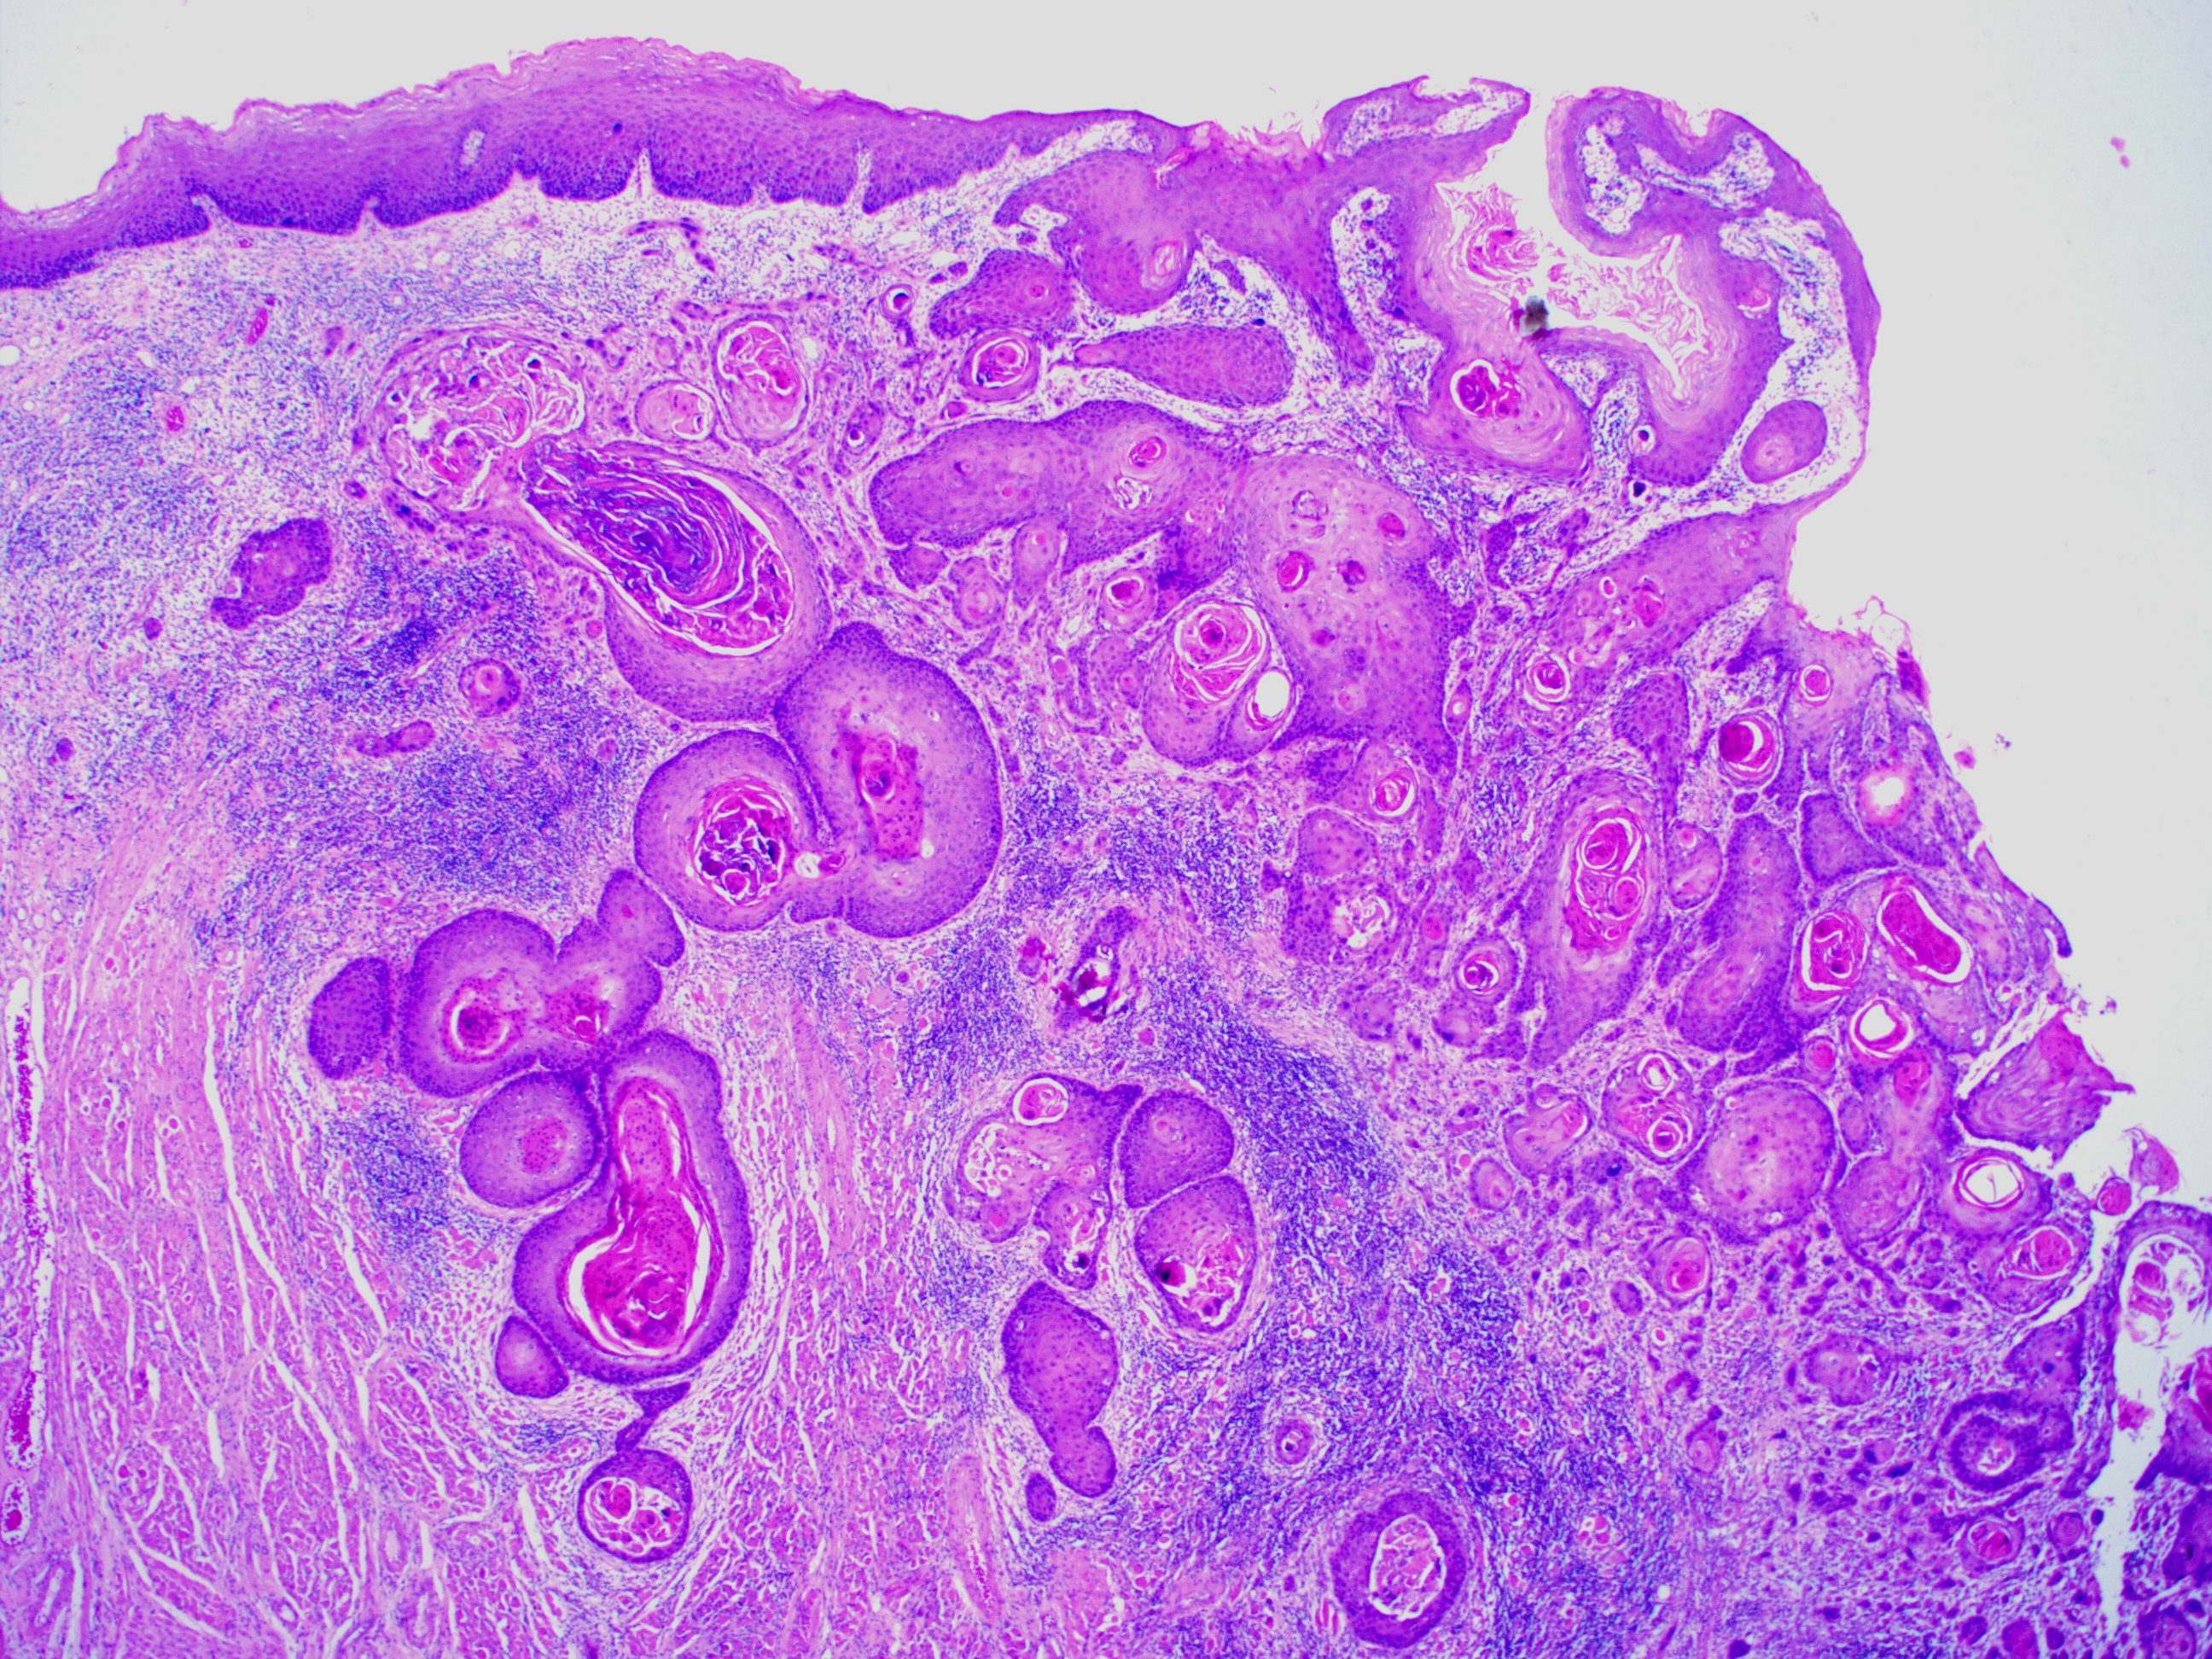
(H&E, ×20)
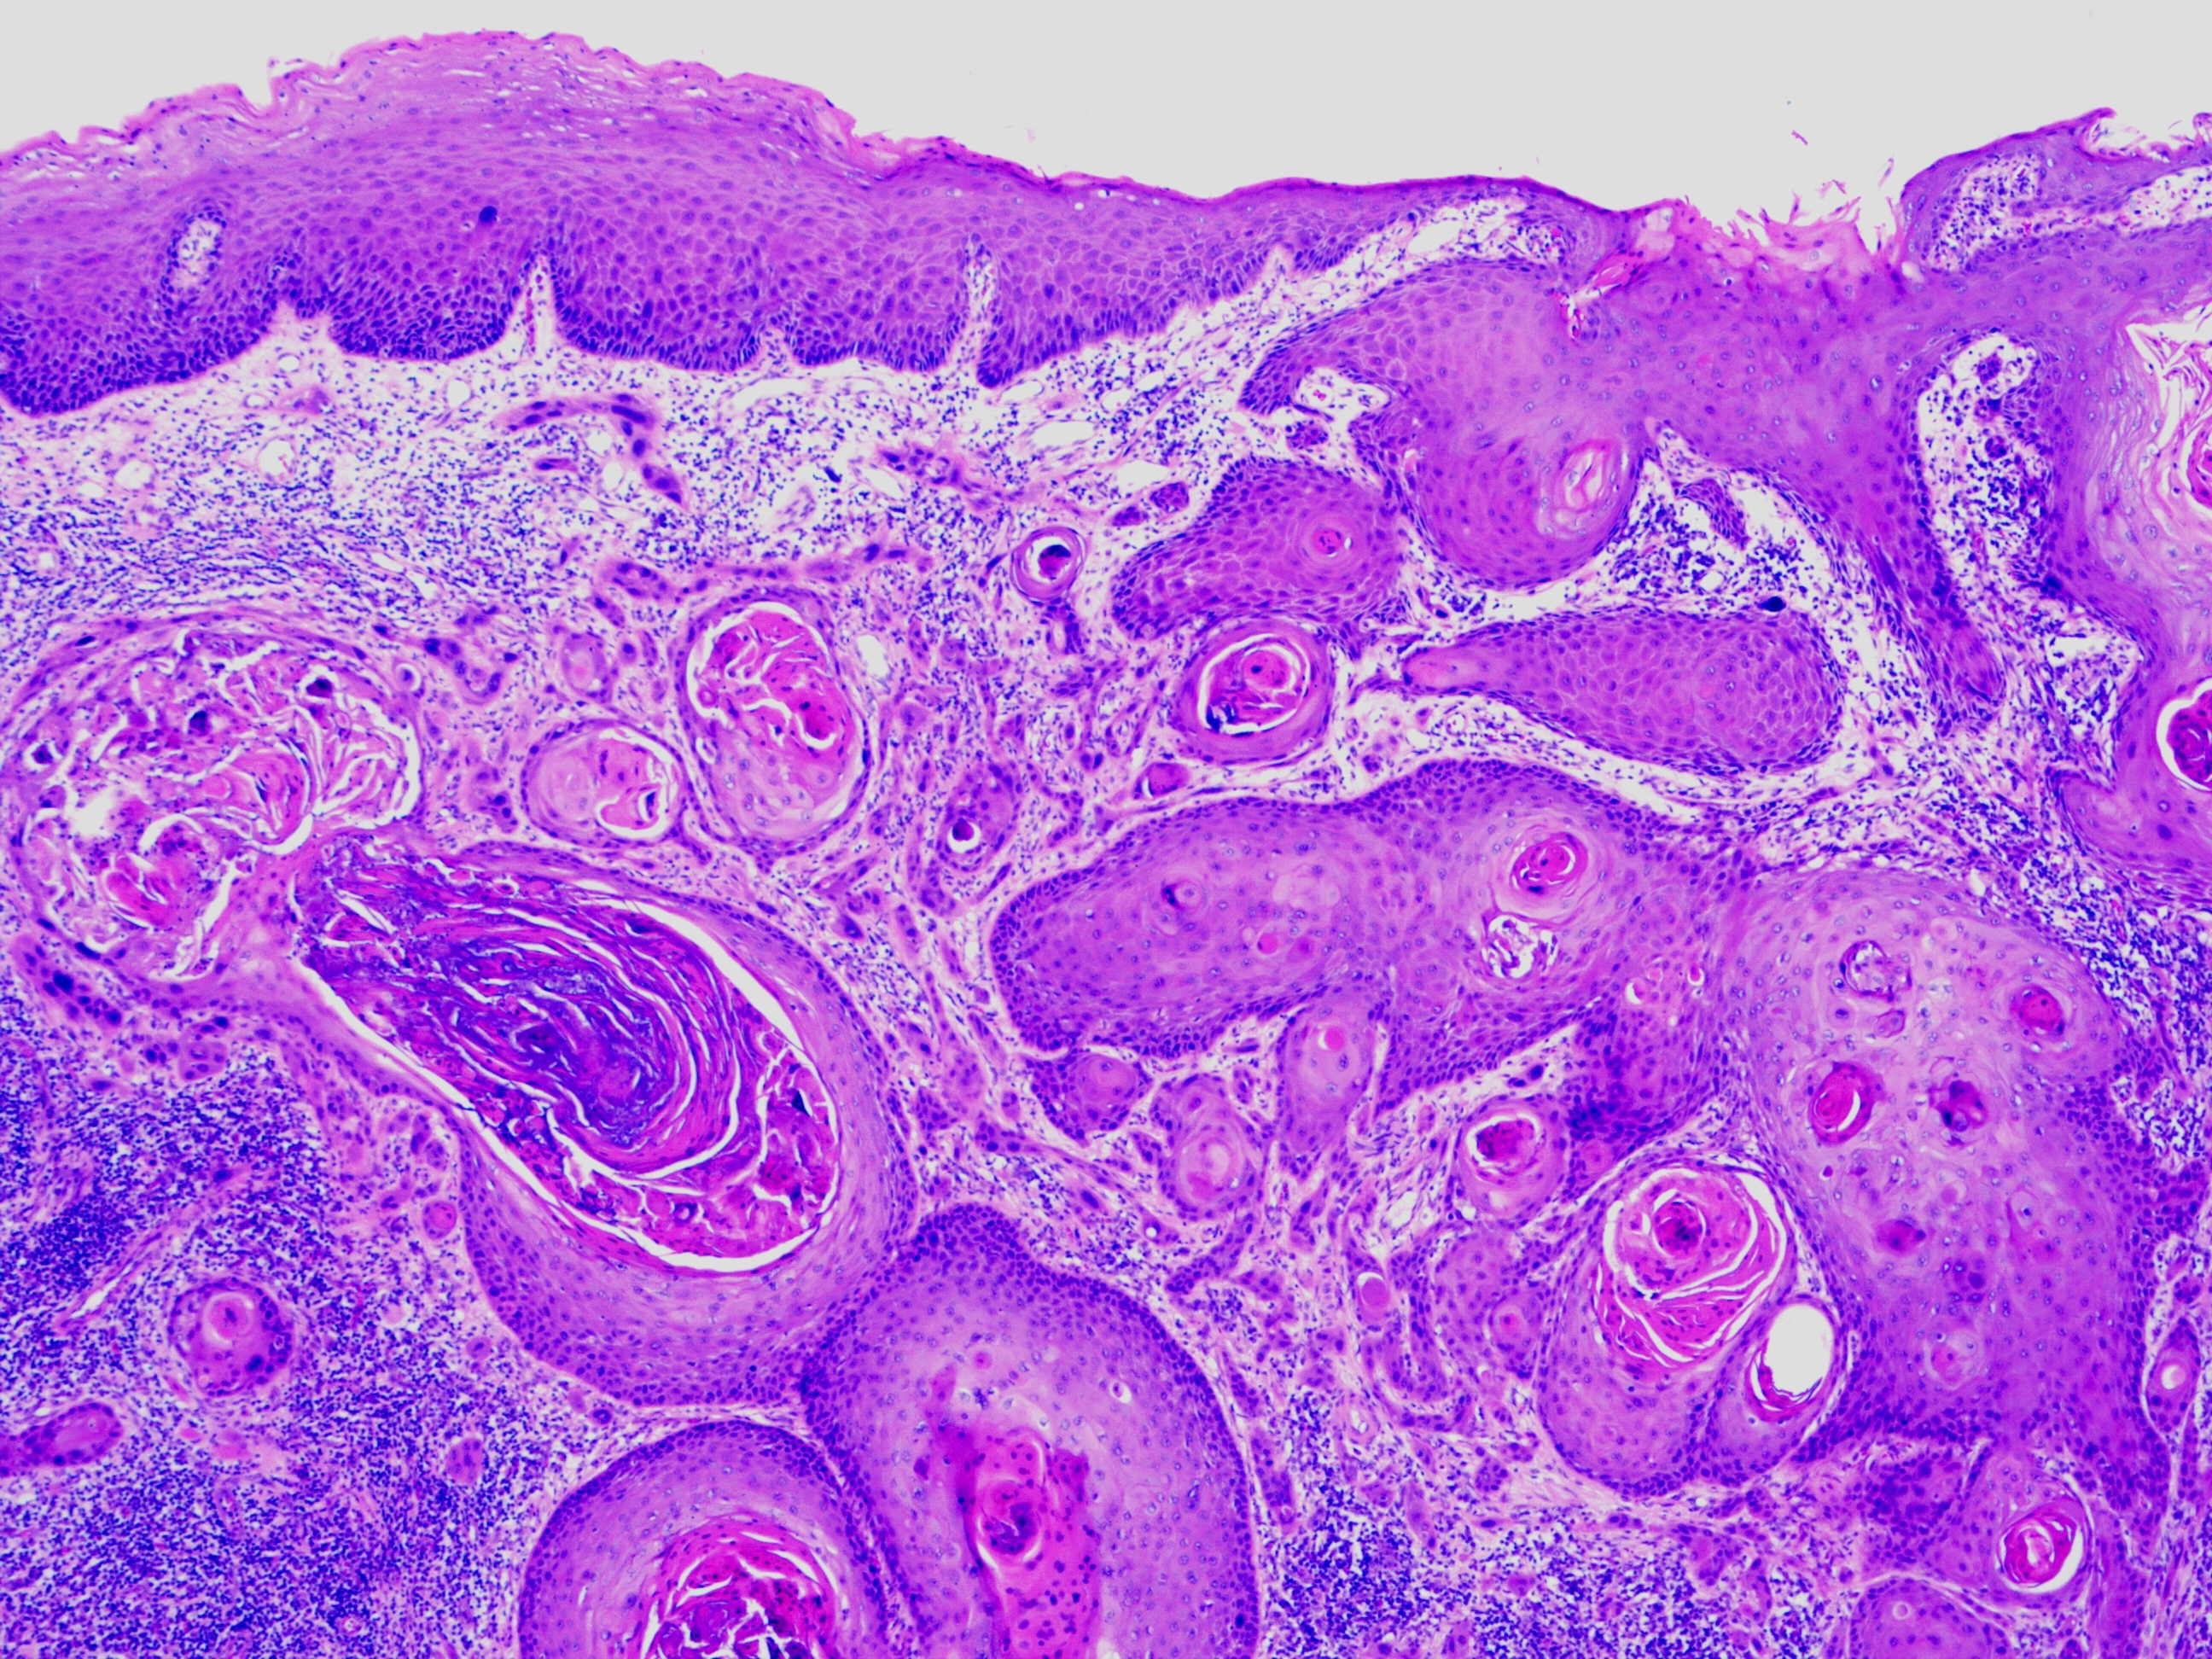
(H&E, ×40)
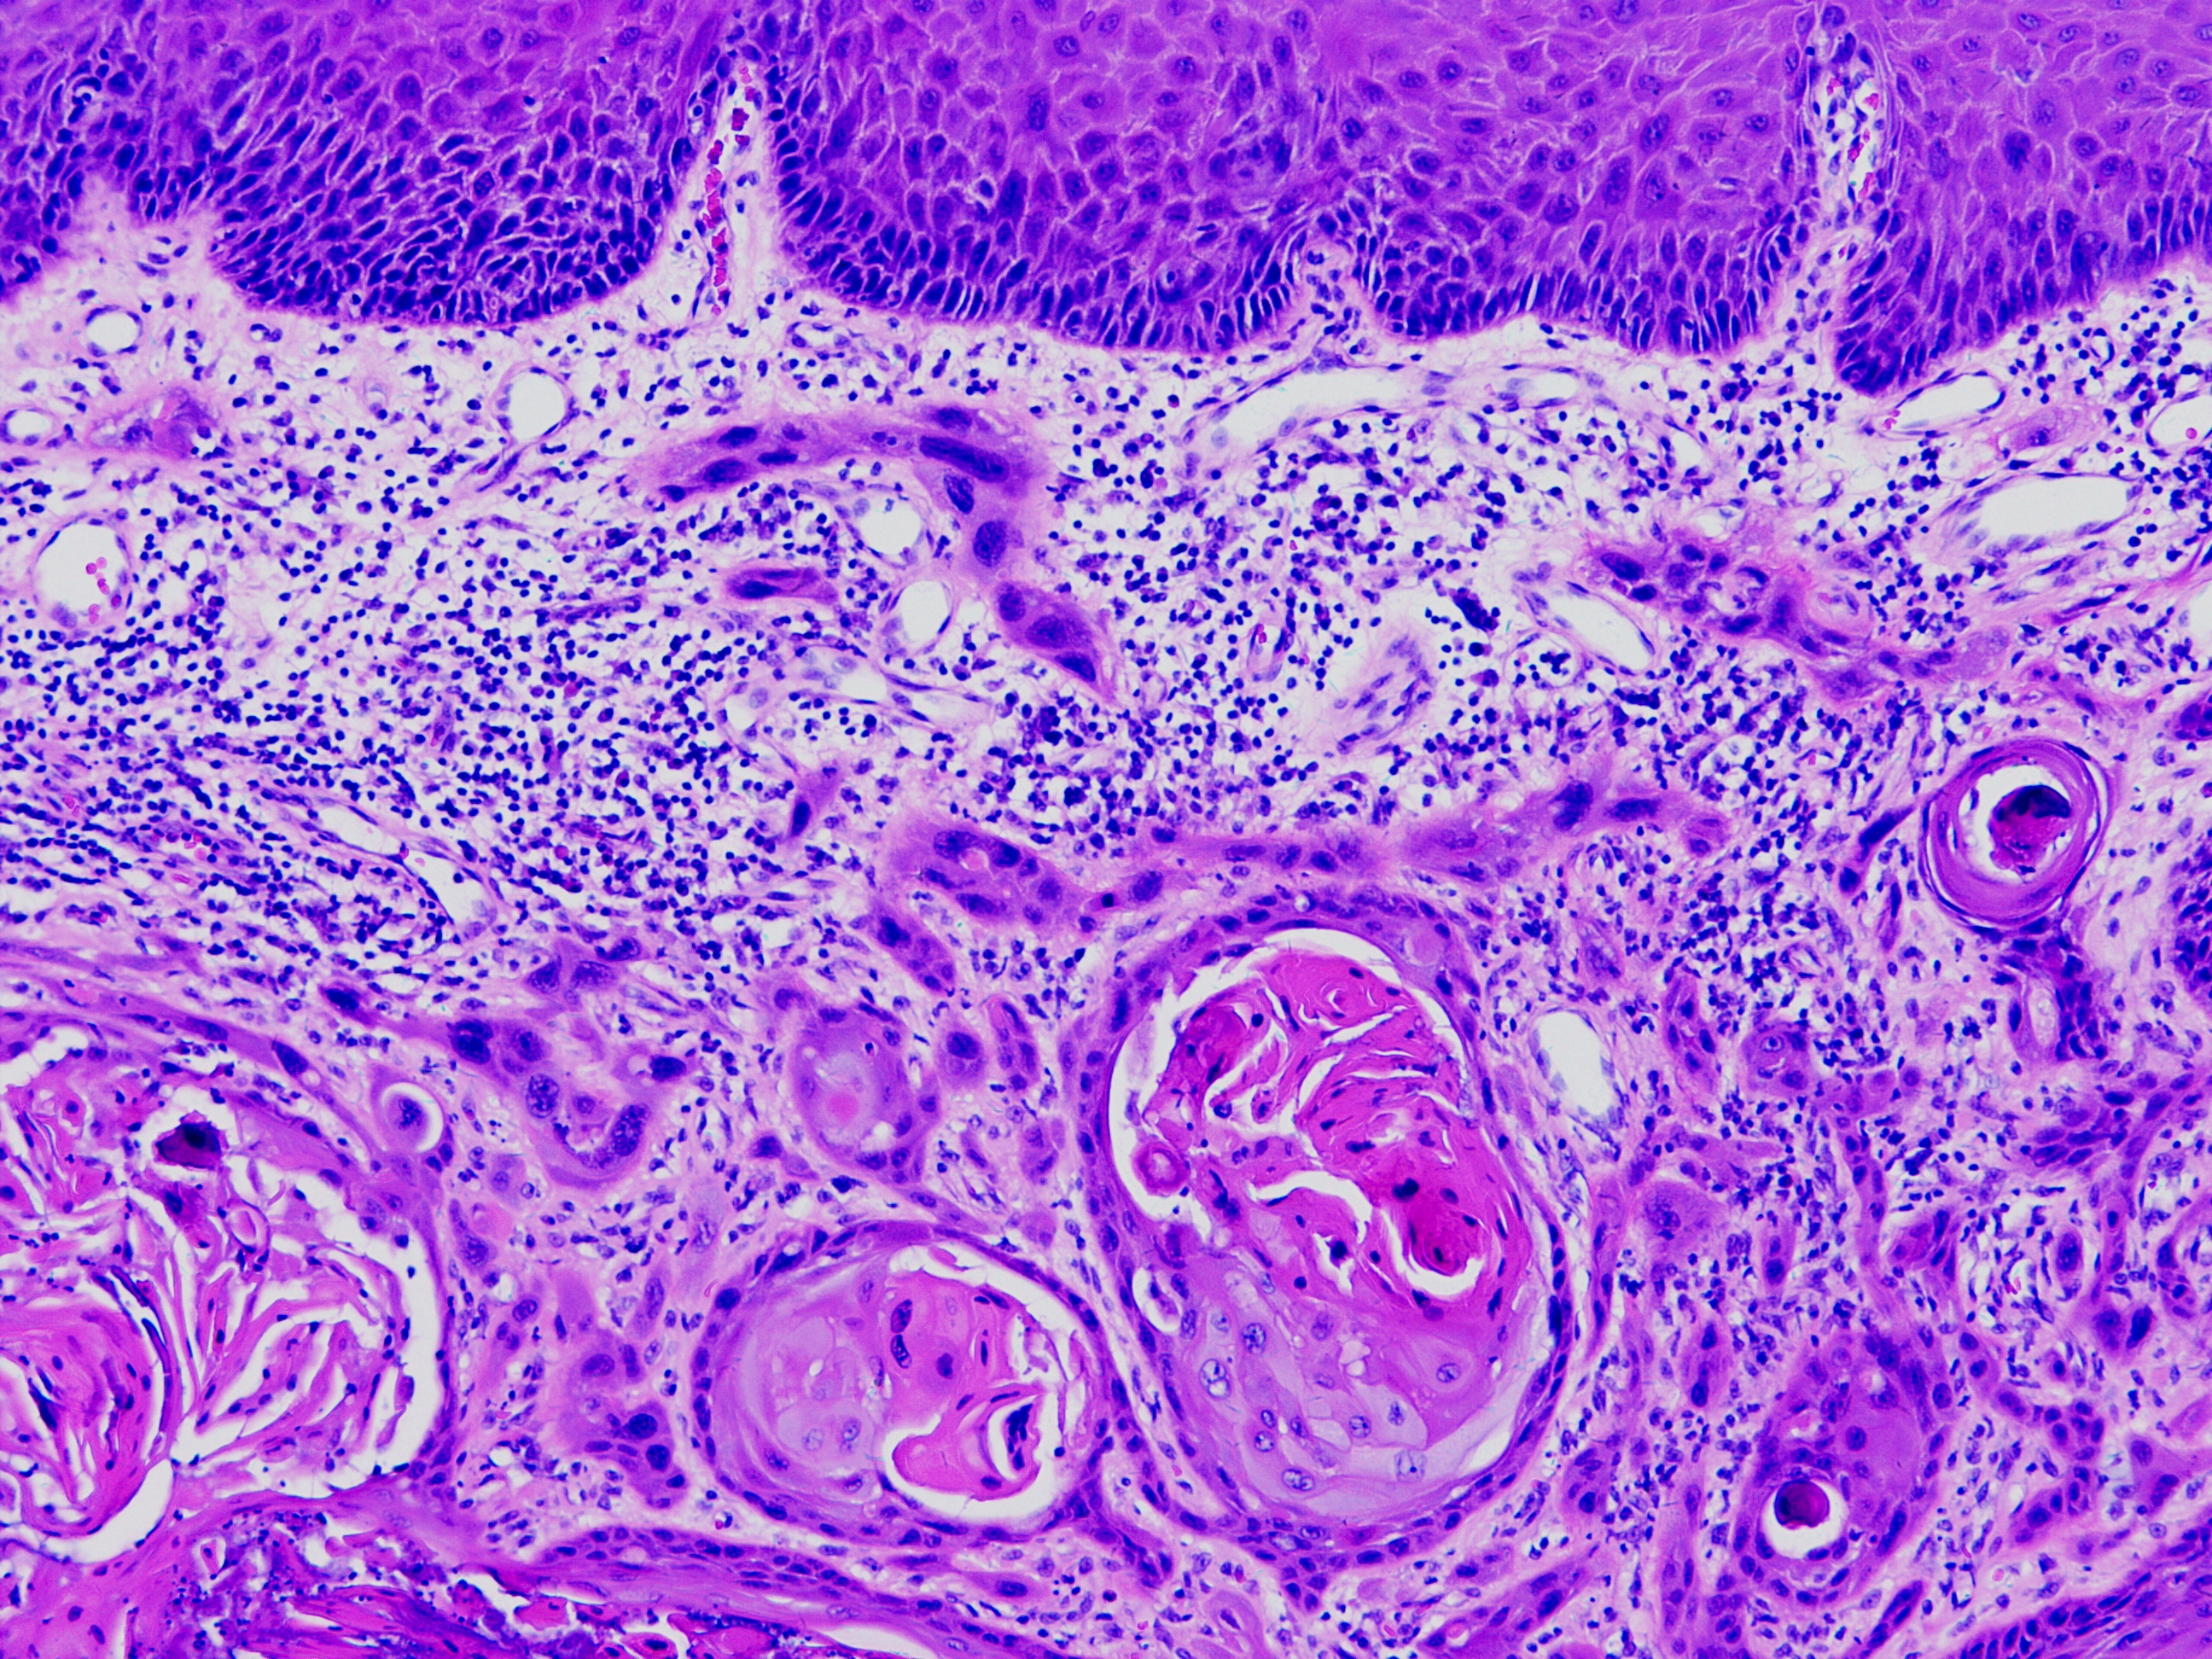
(H&E, ×100)
Paraffin section from the gingiva or jaw, H&E: three views of one area from the lesion.
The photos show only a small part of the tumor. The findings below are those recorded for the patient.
The recorded diagnosis is moderately differentiated squamous cell carcinoma (G2). The record notes metastasis to head and neck lymph nodes. The record does not list perineural invasion or vascular invasion. The resection margin was negative.